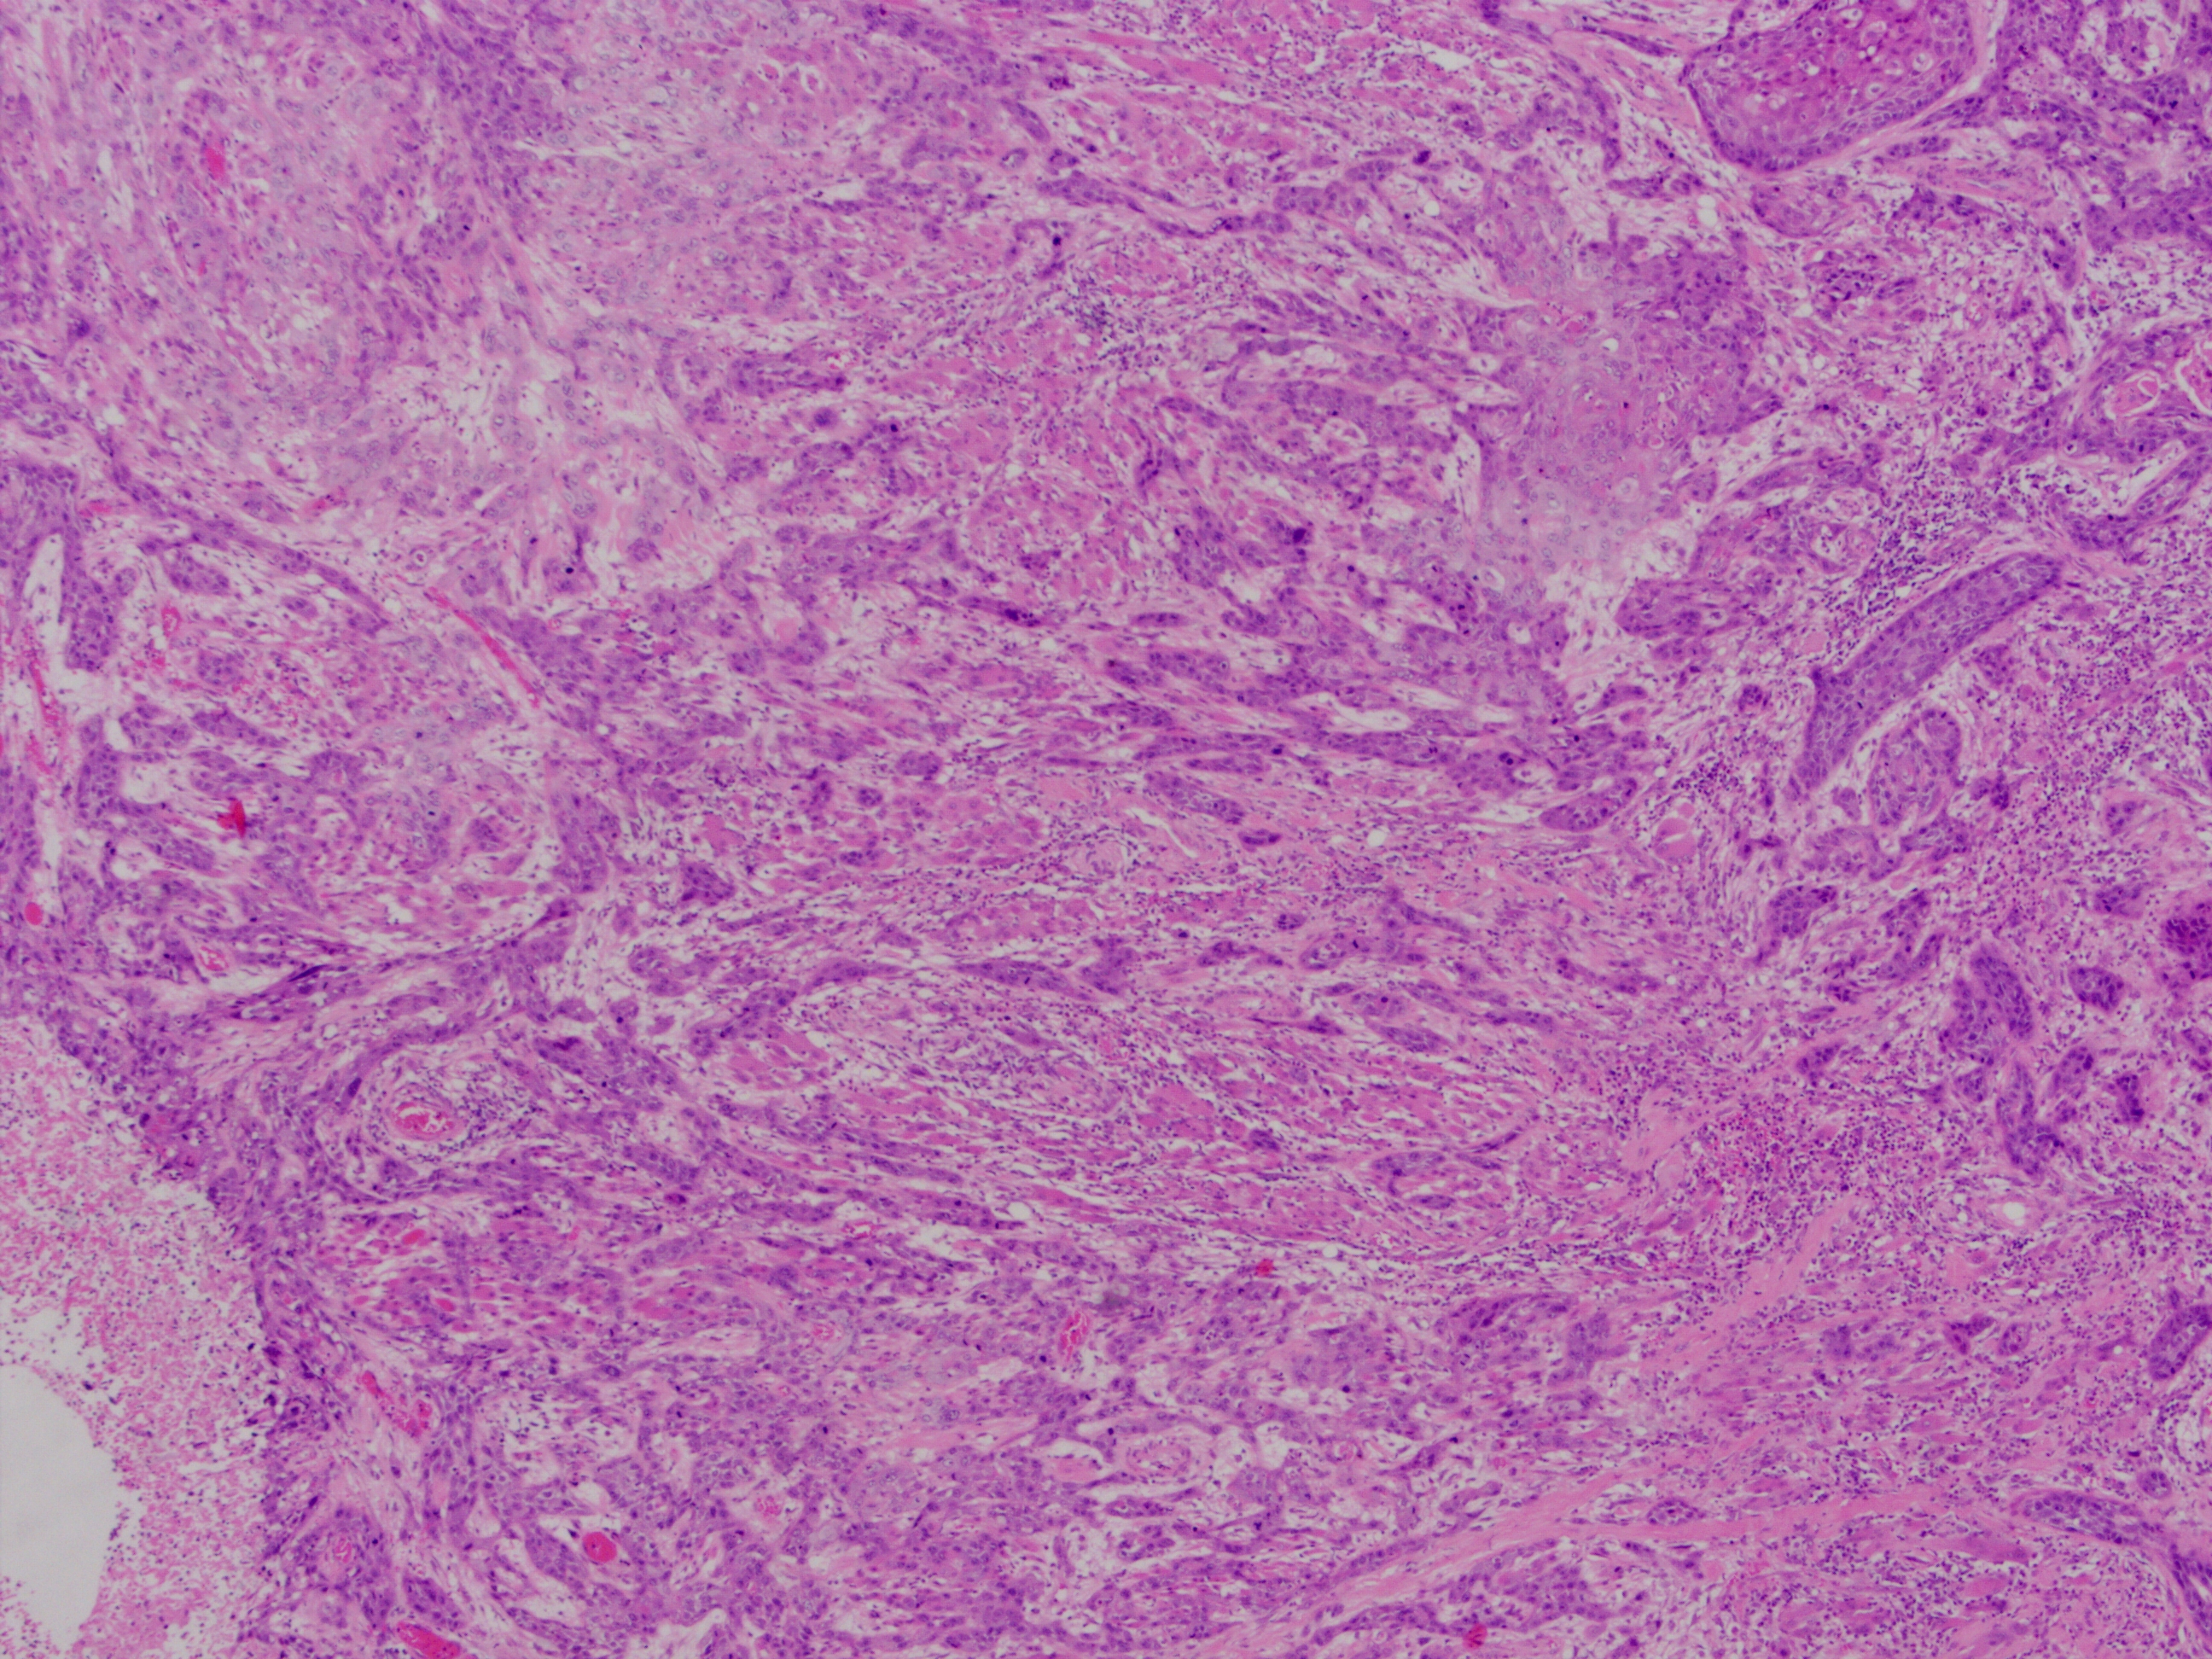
Figure 1. H&E, original magnification x40.
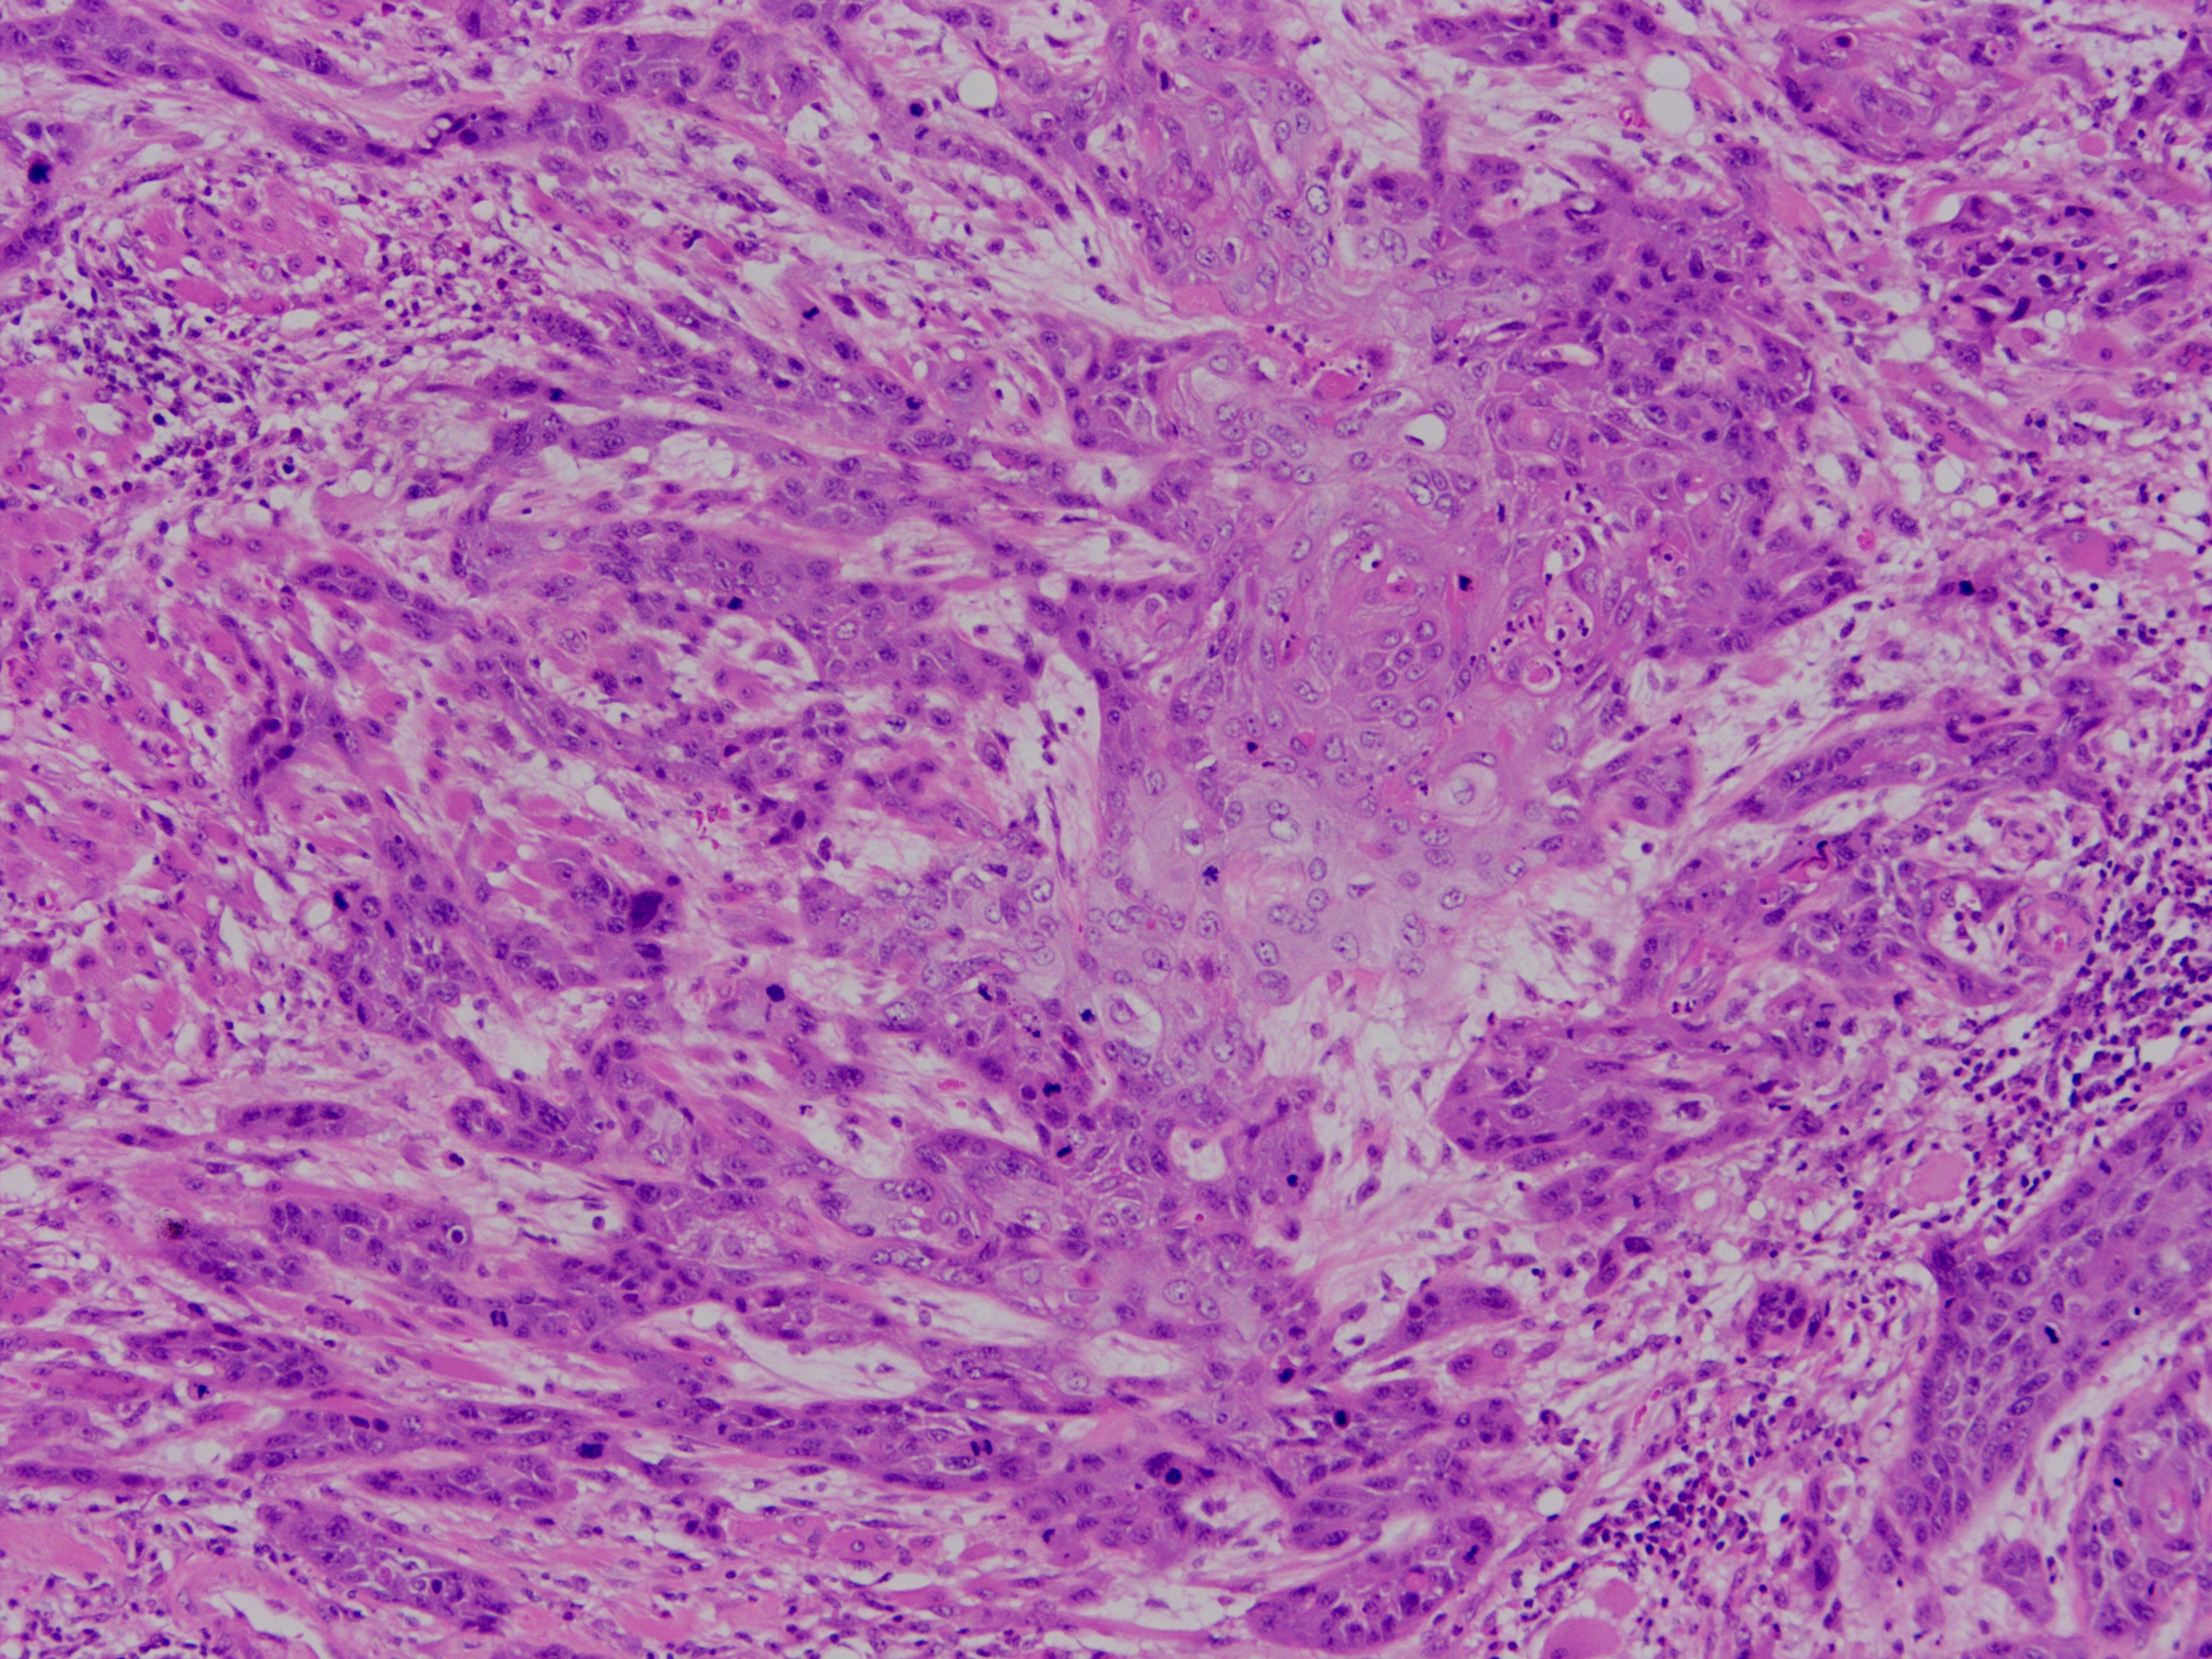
Figure 2. H&E, original magnification x100.
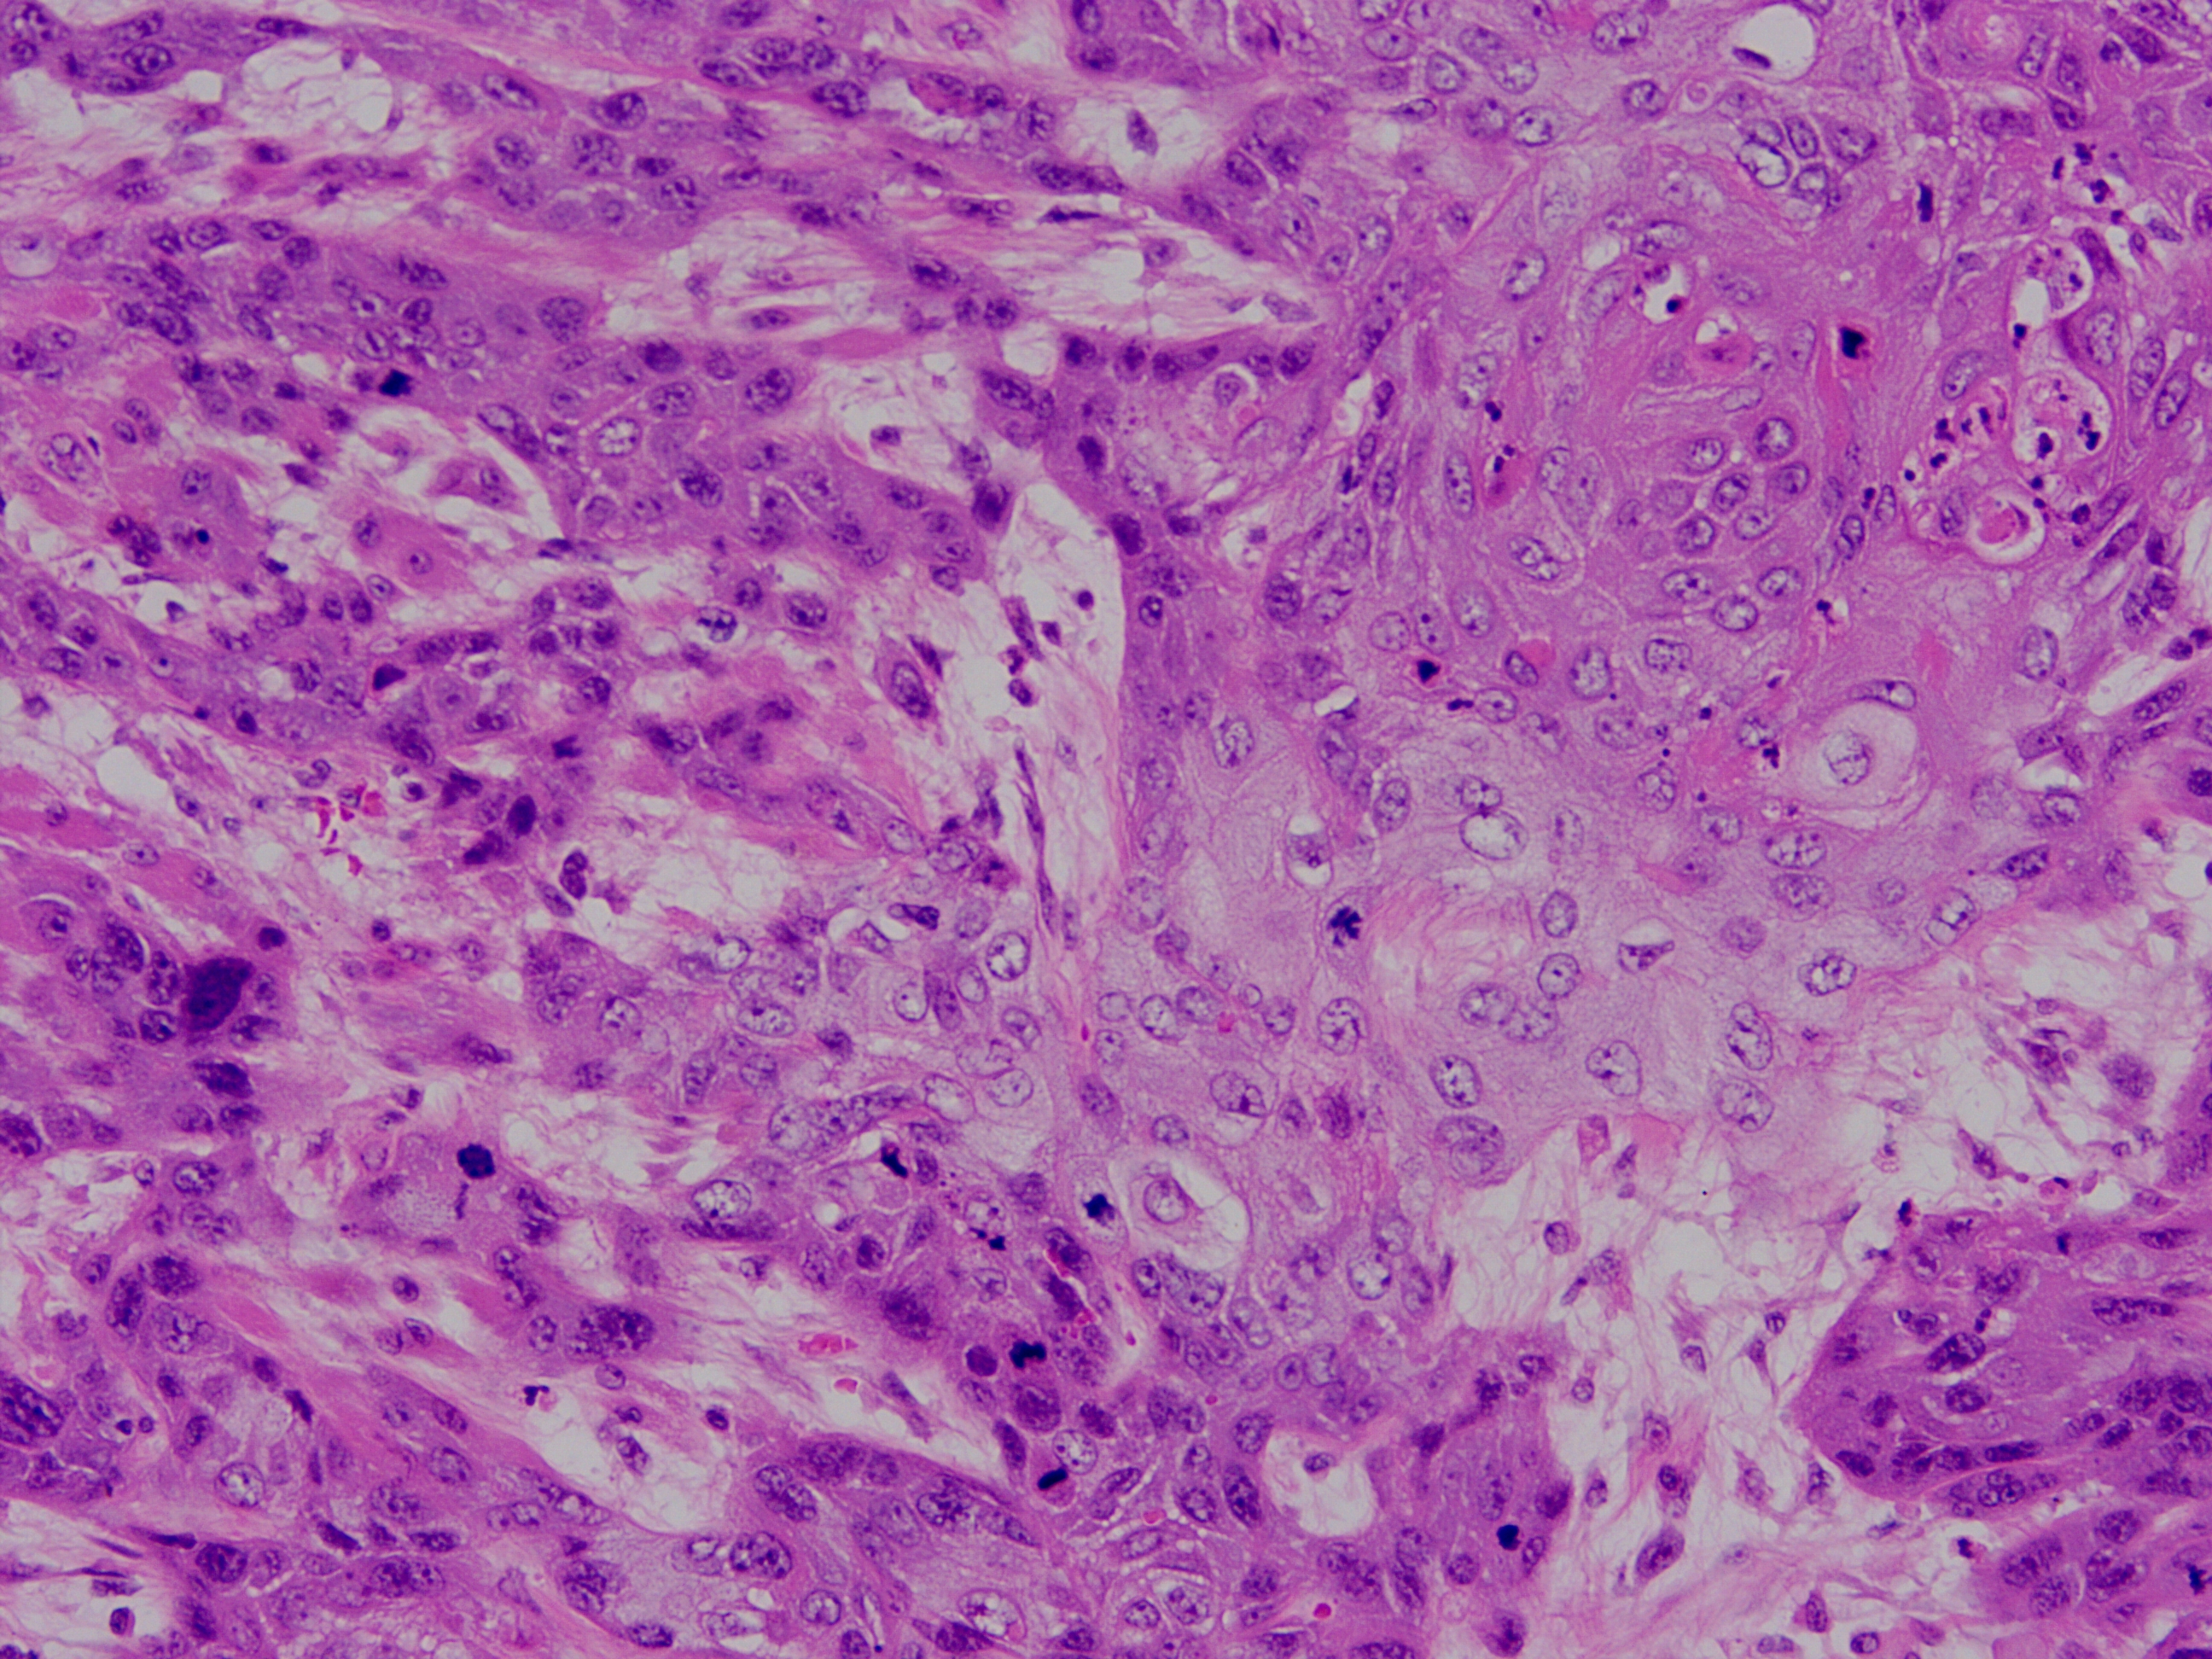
Figure 3. H&E, original magnification x200.
Histology of a lesion of the tongue (H&E). The pathologist photographed the tumor core.
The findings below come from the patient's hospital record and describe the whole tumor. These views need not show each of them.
The recorded diagnosis is squamous cell carcinoma (SCC), moderately differentiated. The record notes perineural invasion. The record shows no intravascular tumor emboli or metastasis to head and neck lymph nodes. The record gives the resection margin as negative.